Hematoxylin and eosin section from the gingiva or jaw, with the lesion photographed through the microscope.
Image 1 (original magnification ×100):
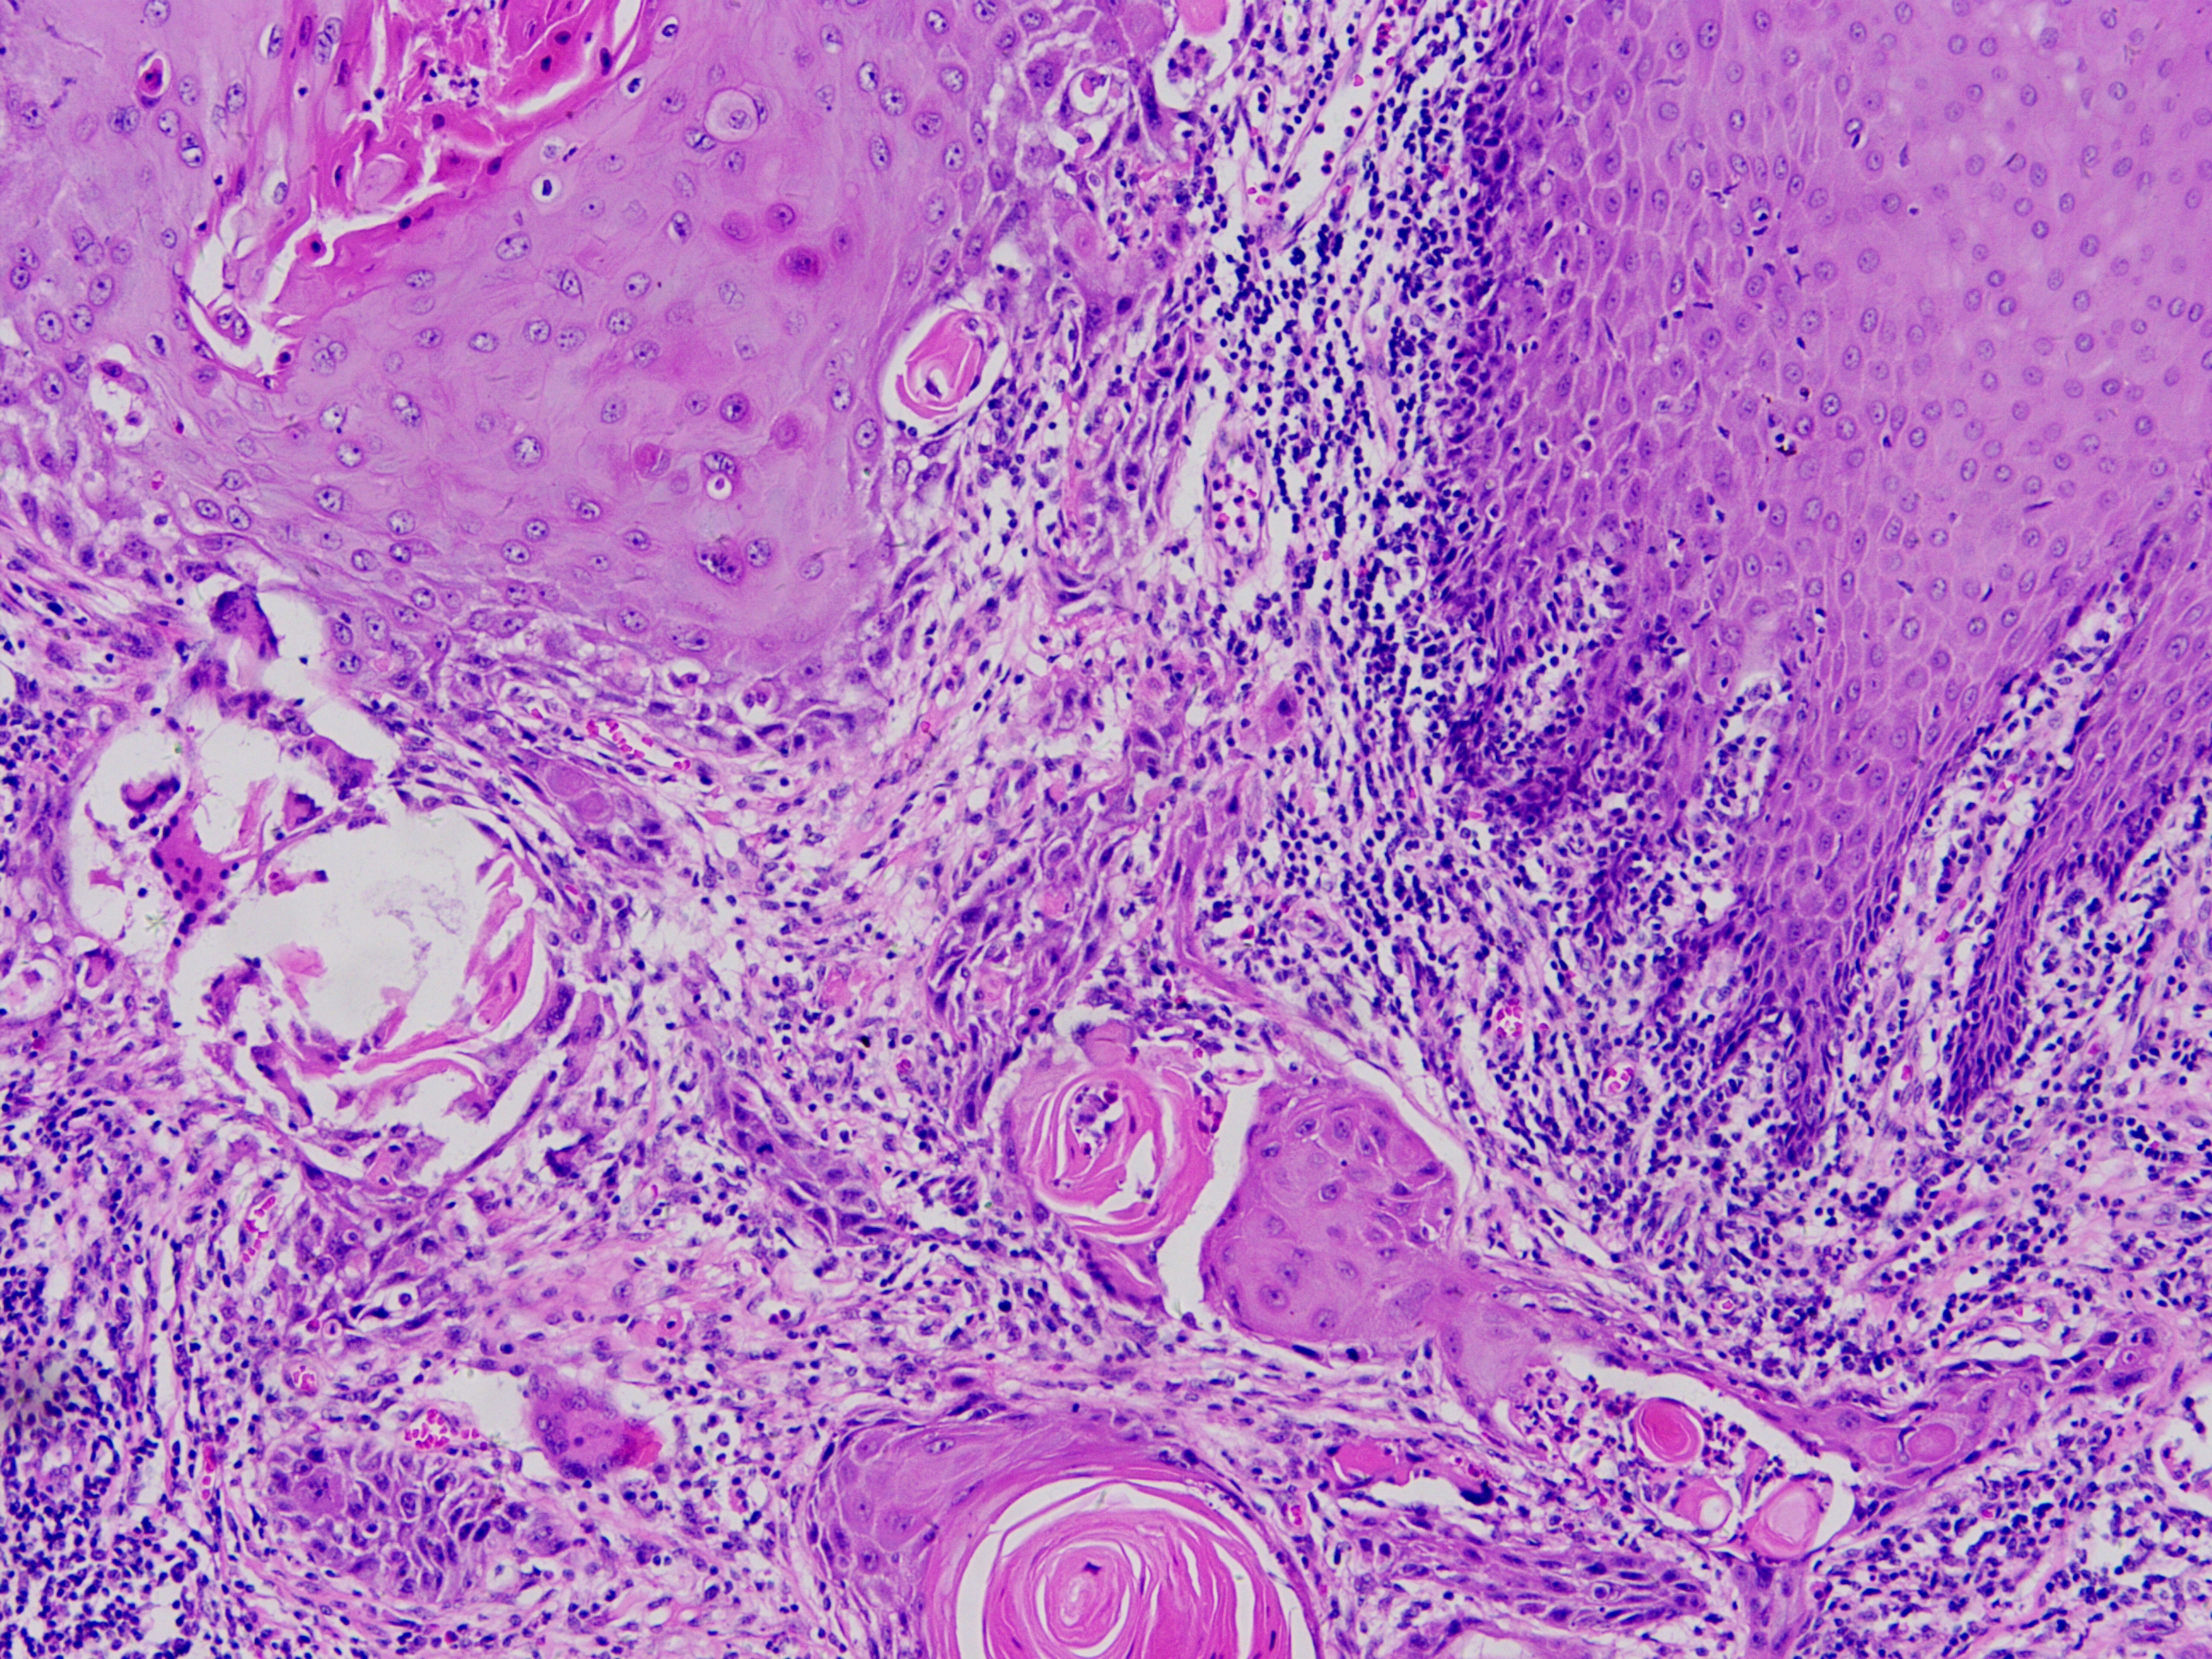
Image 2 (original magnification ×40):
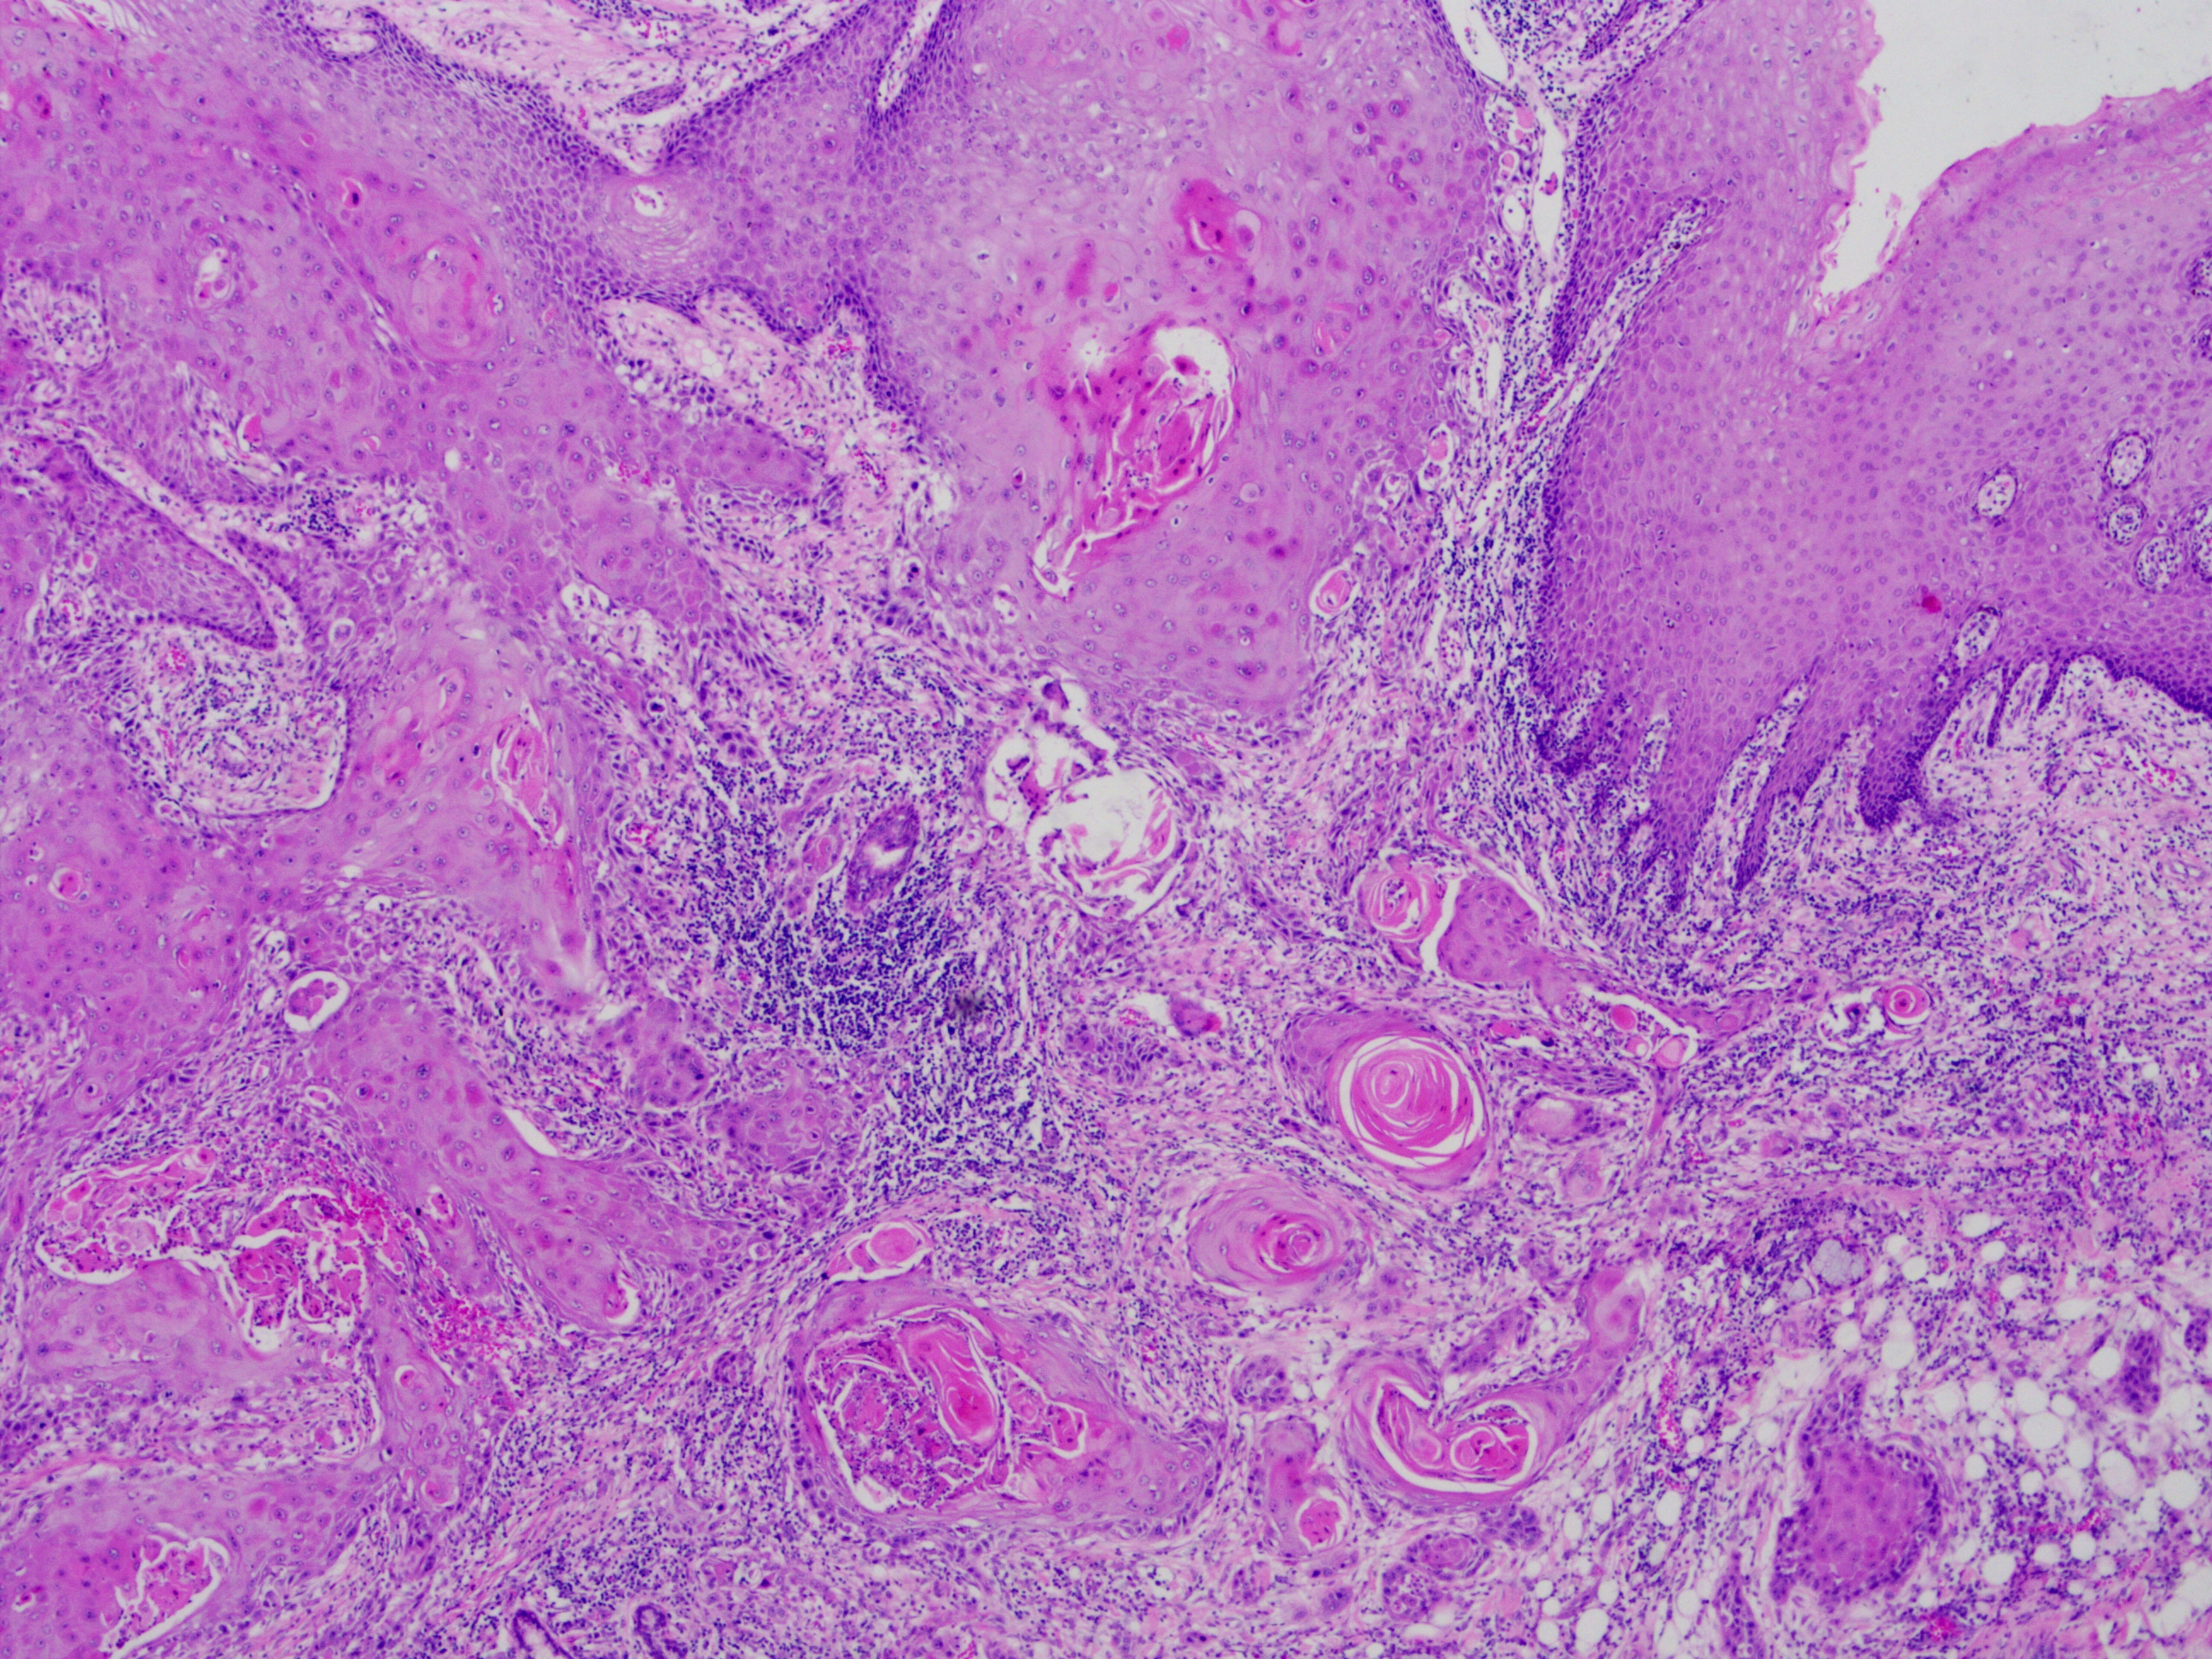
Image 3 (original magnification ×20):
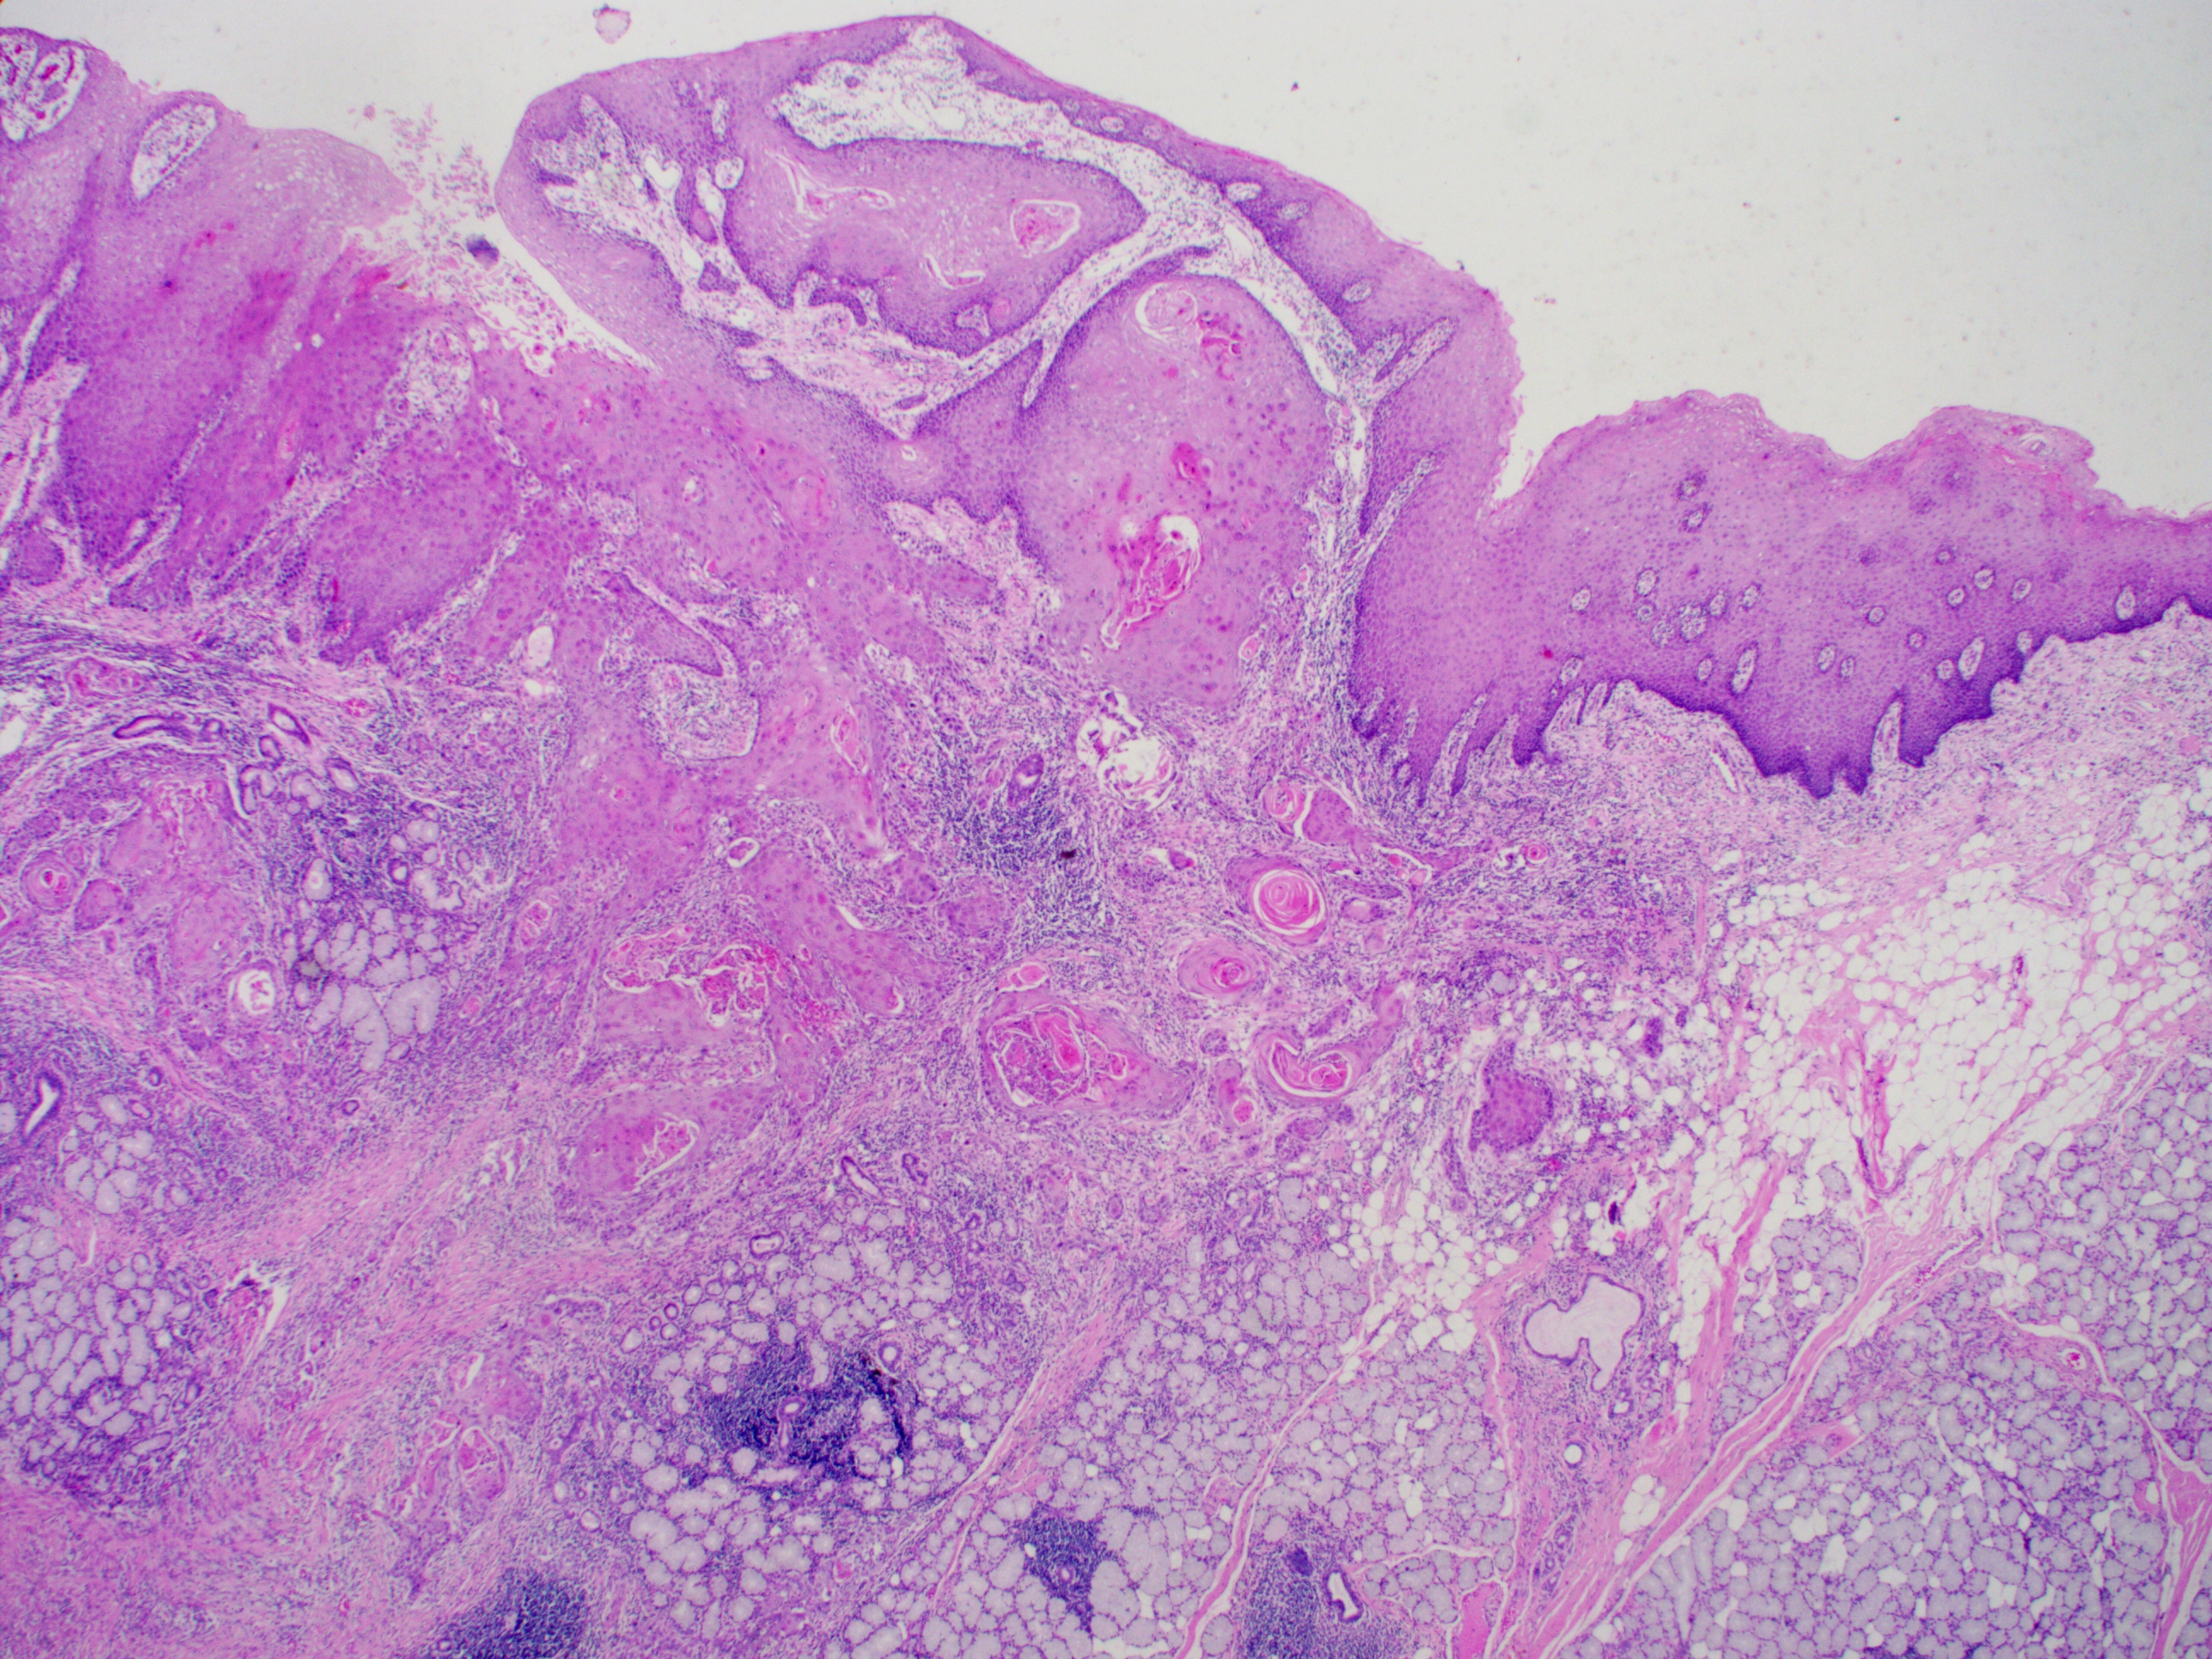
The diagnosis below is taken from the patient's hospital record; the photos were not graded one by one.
{
  "diagnosis": "oral squamous cell carcinoma",
  "differentiation": "well differentiated"
}